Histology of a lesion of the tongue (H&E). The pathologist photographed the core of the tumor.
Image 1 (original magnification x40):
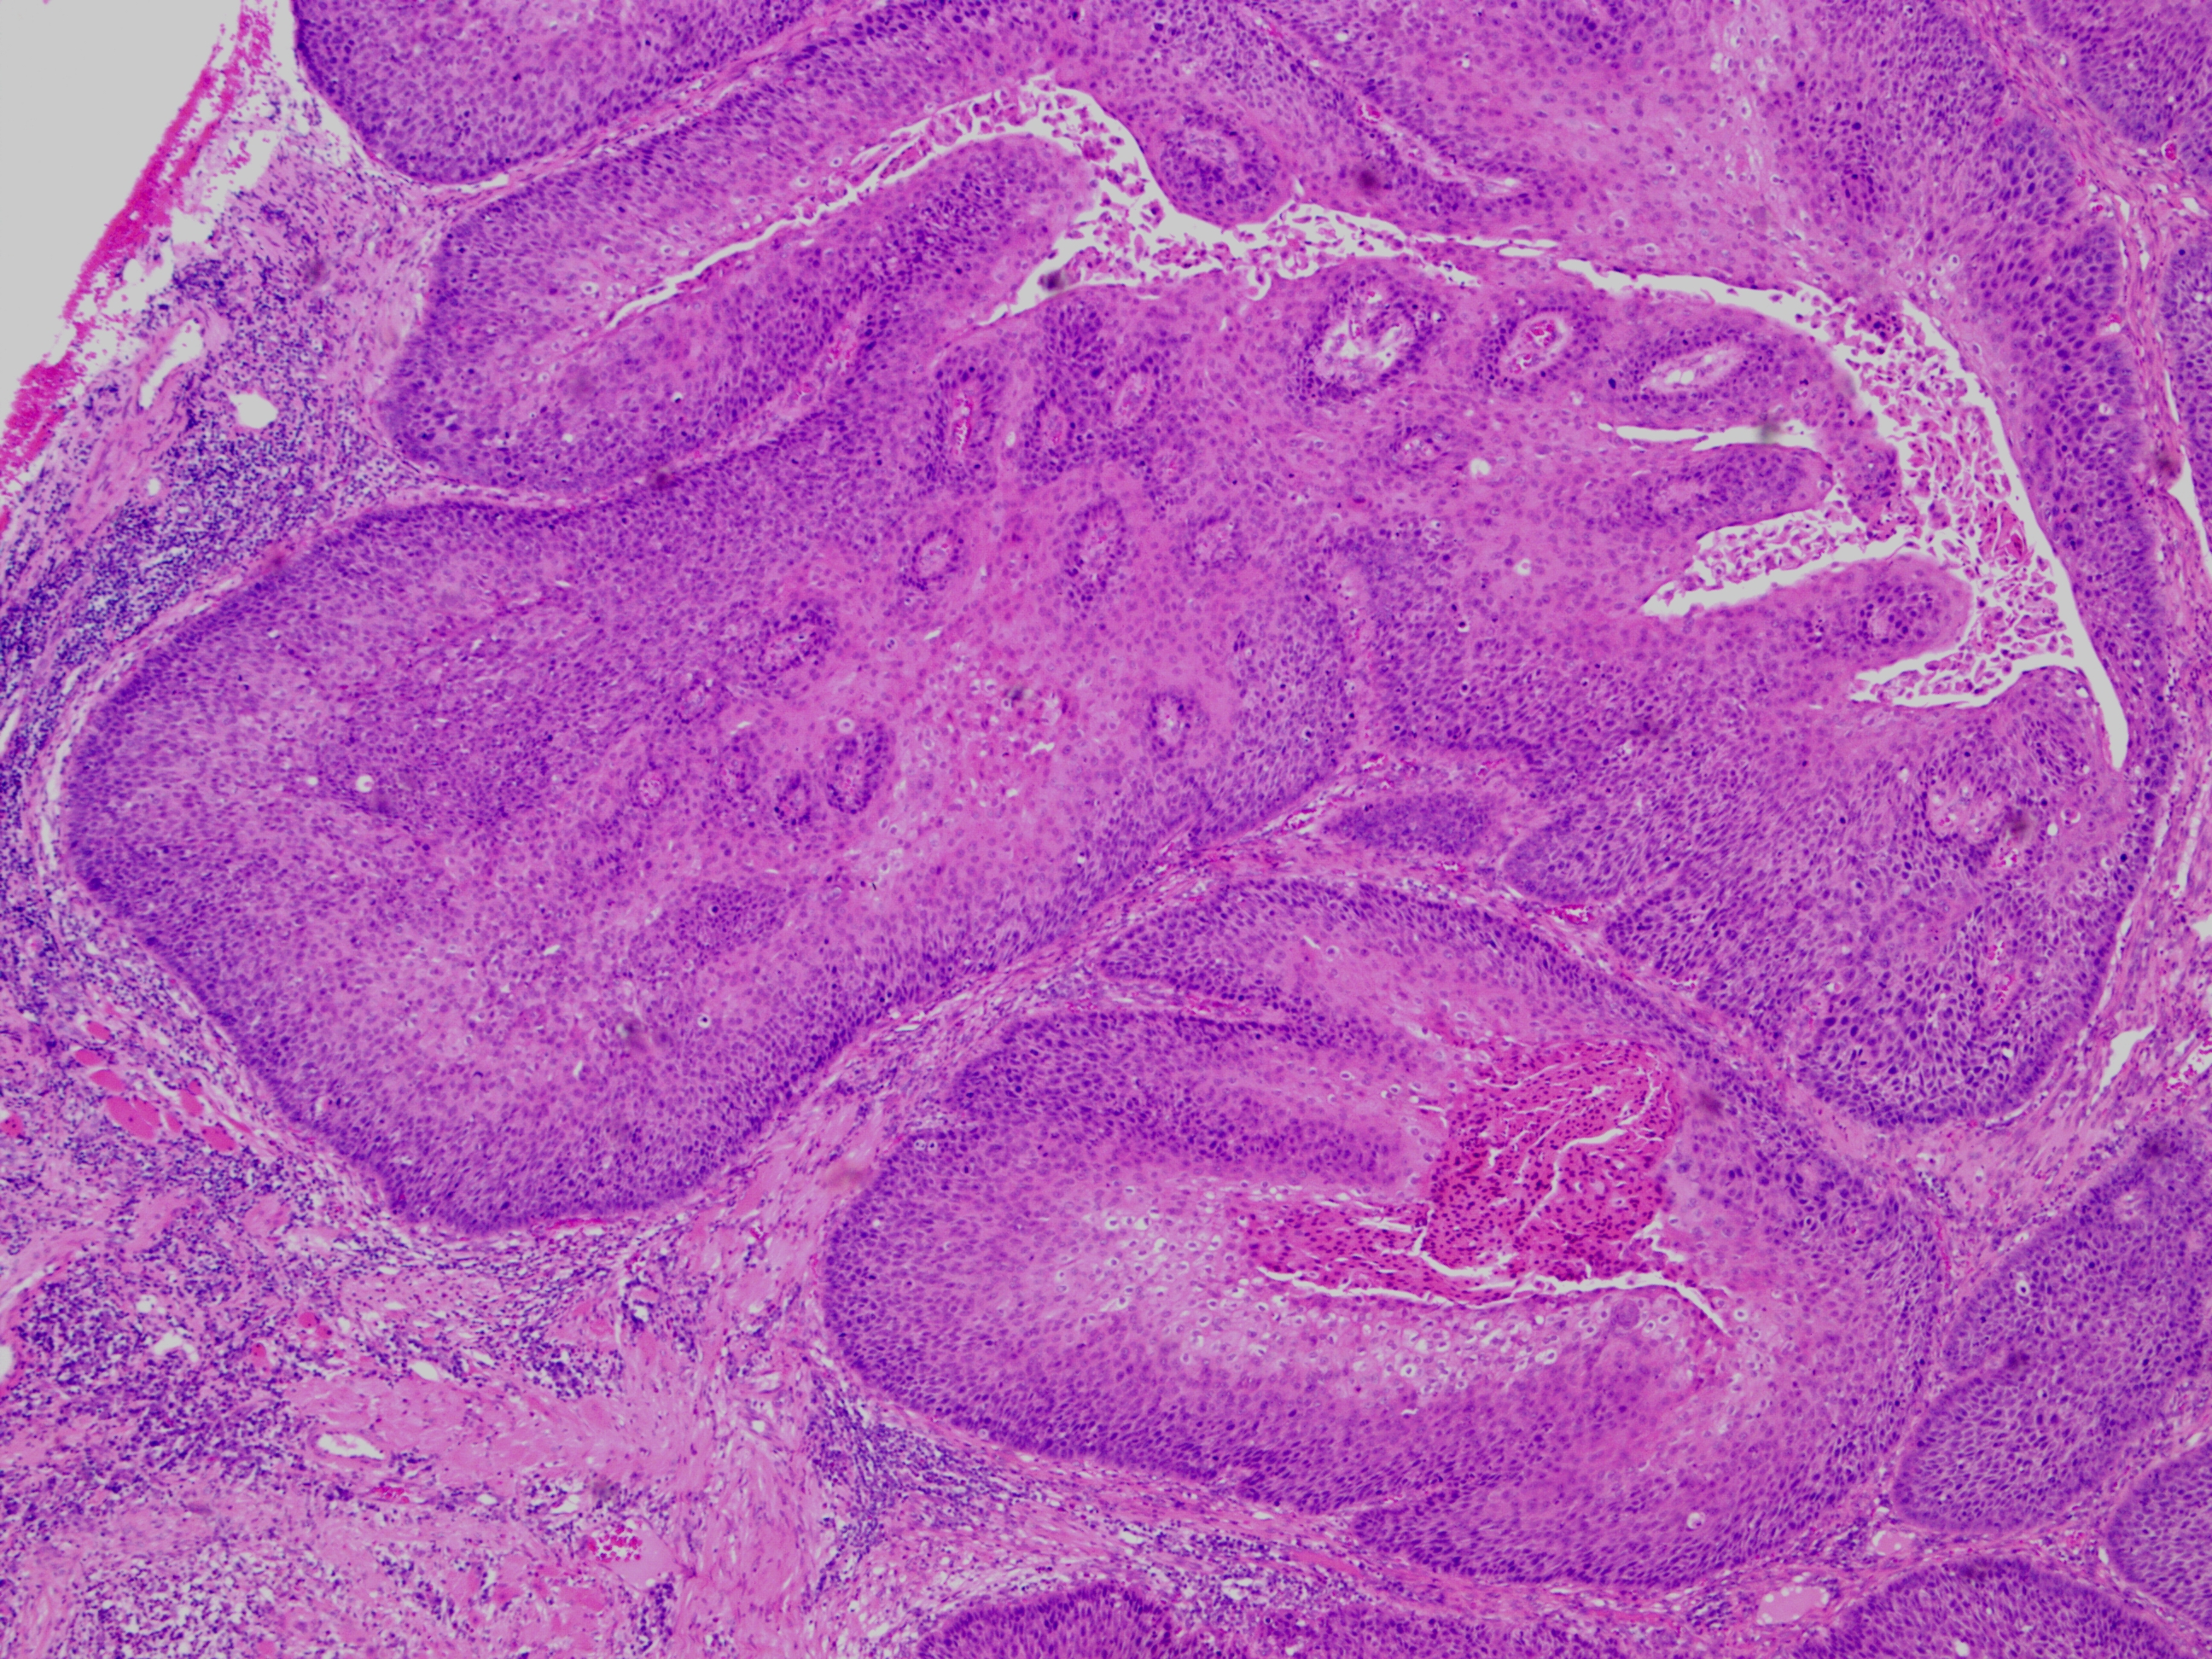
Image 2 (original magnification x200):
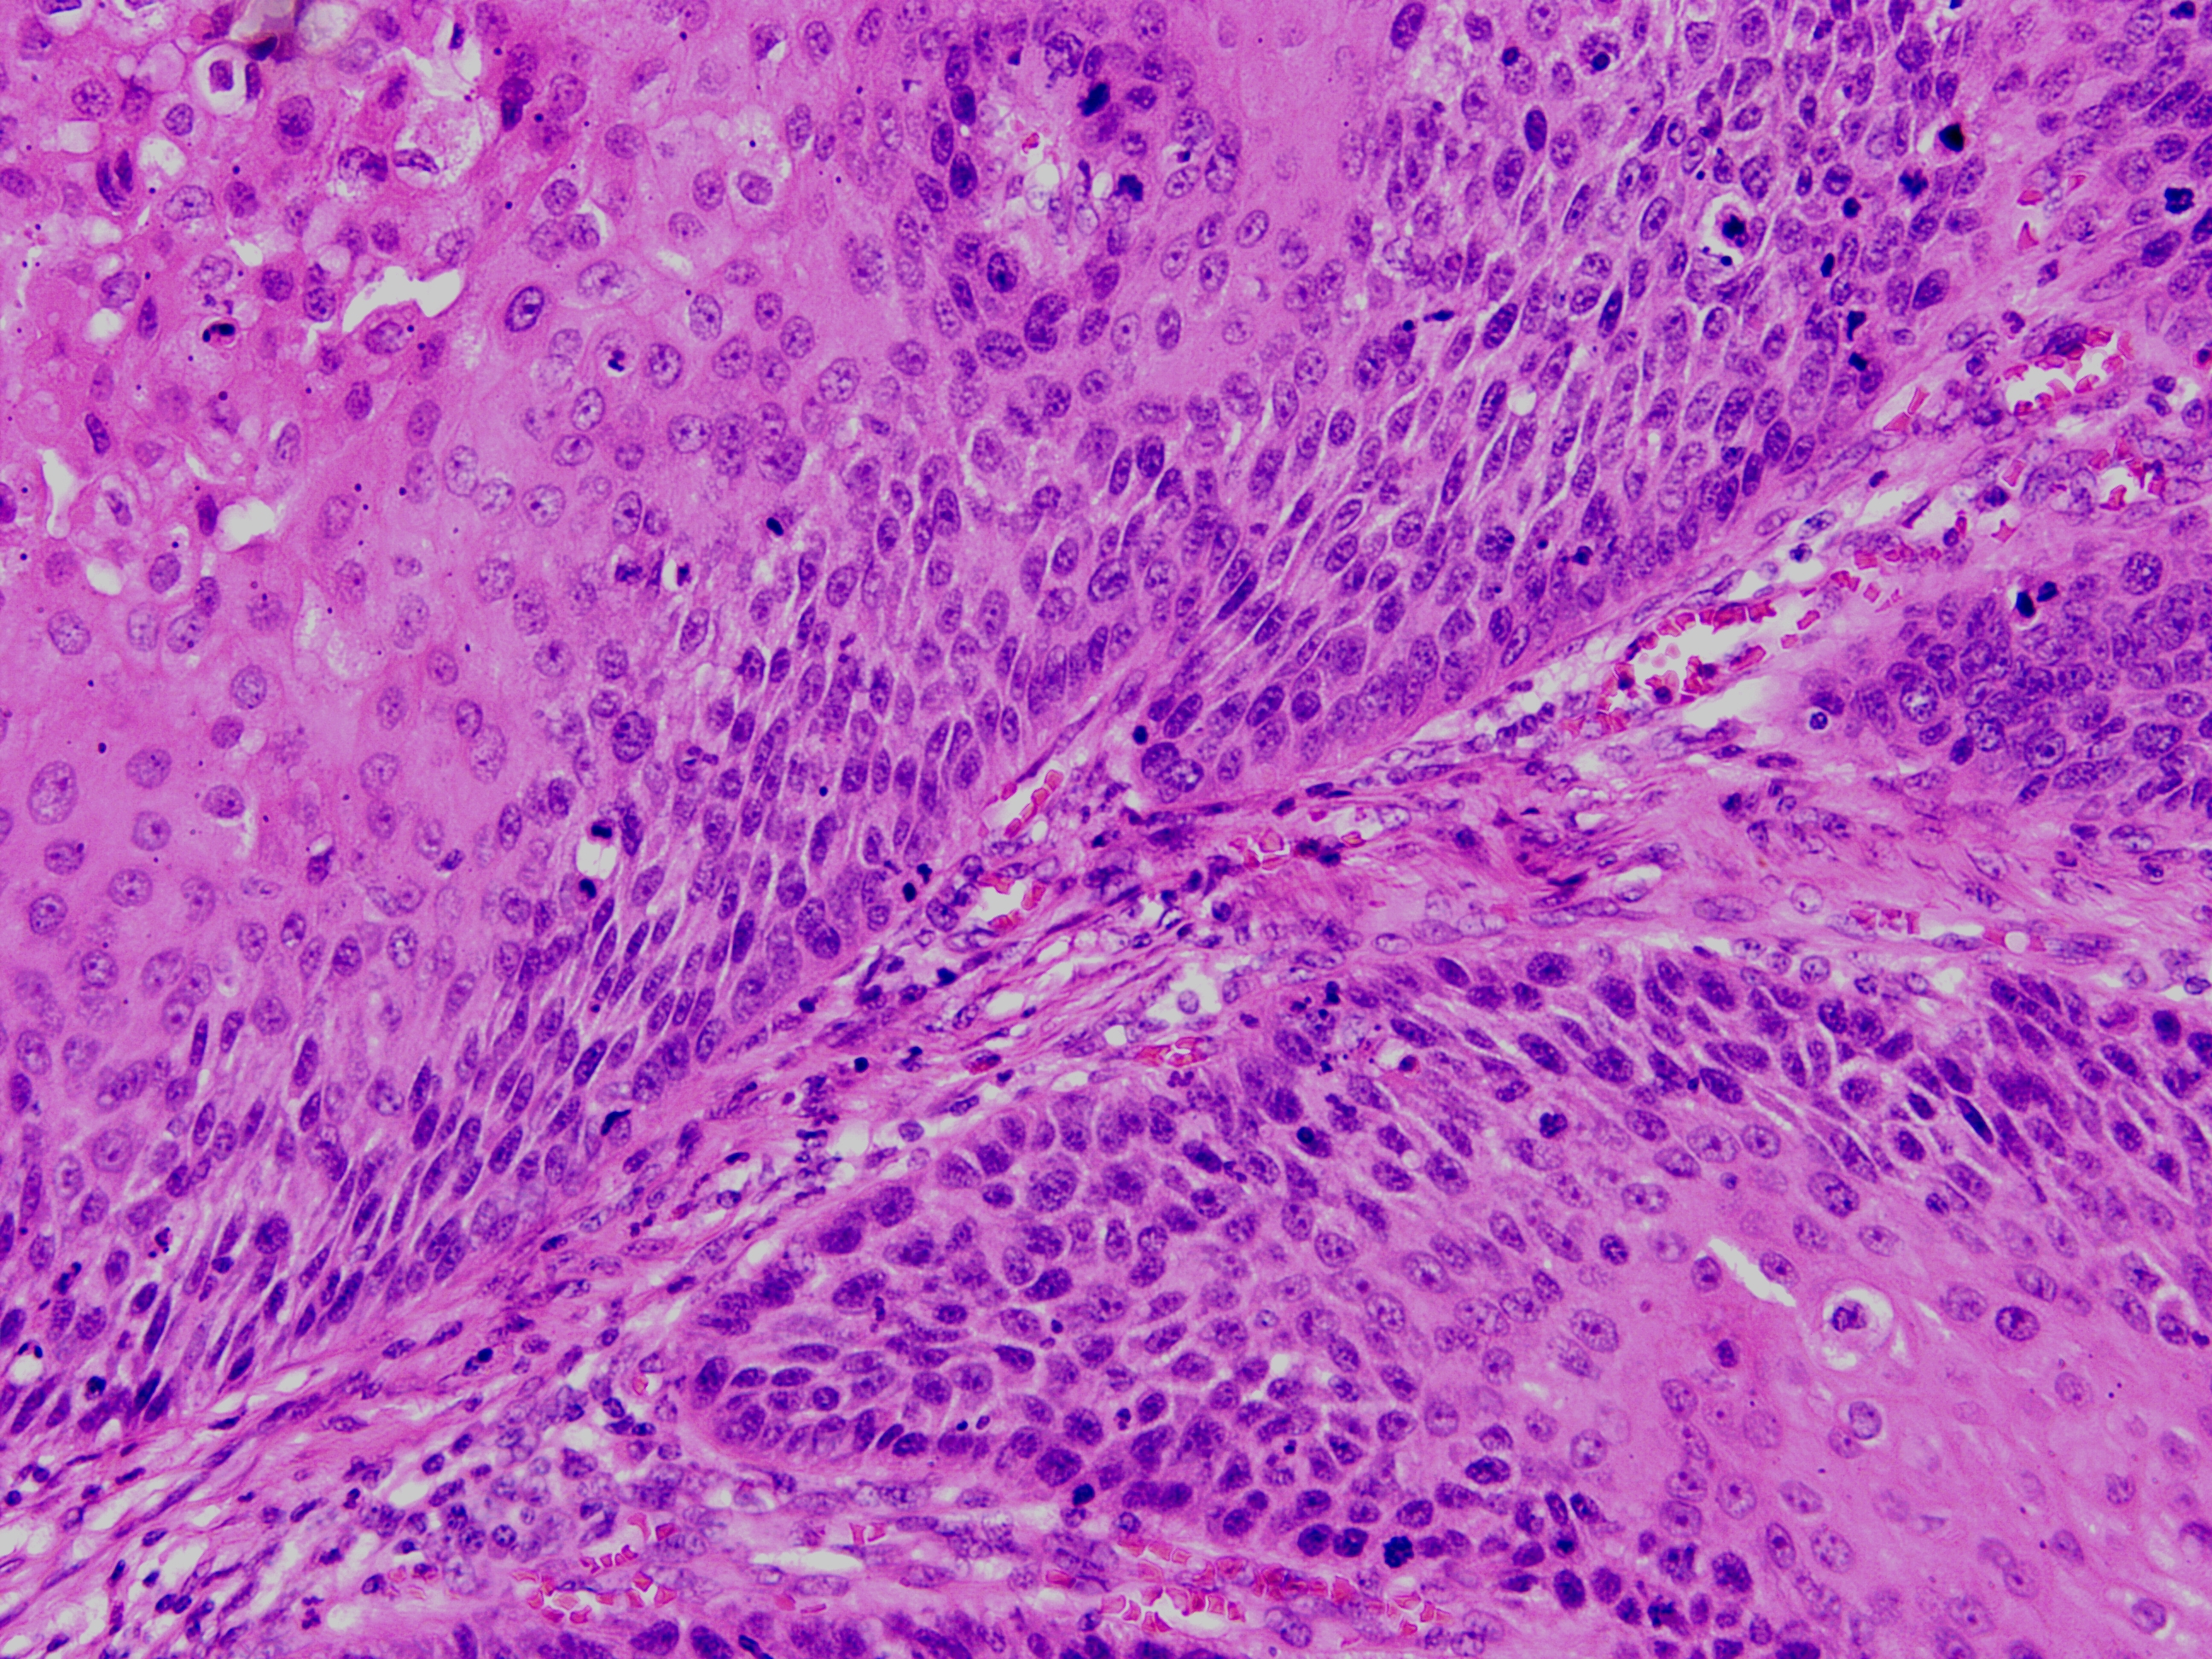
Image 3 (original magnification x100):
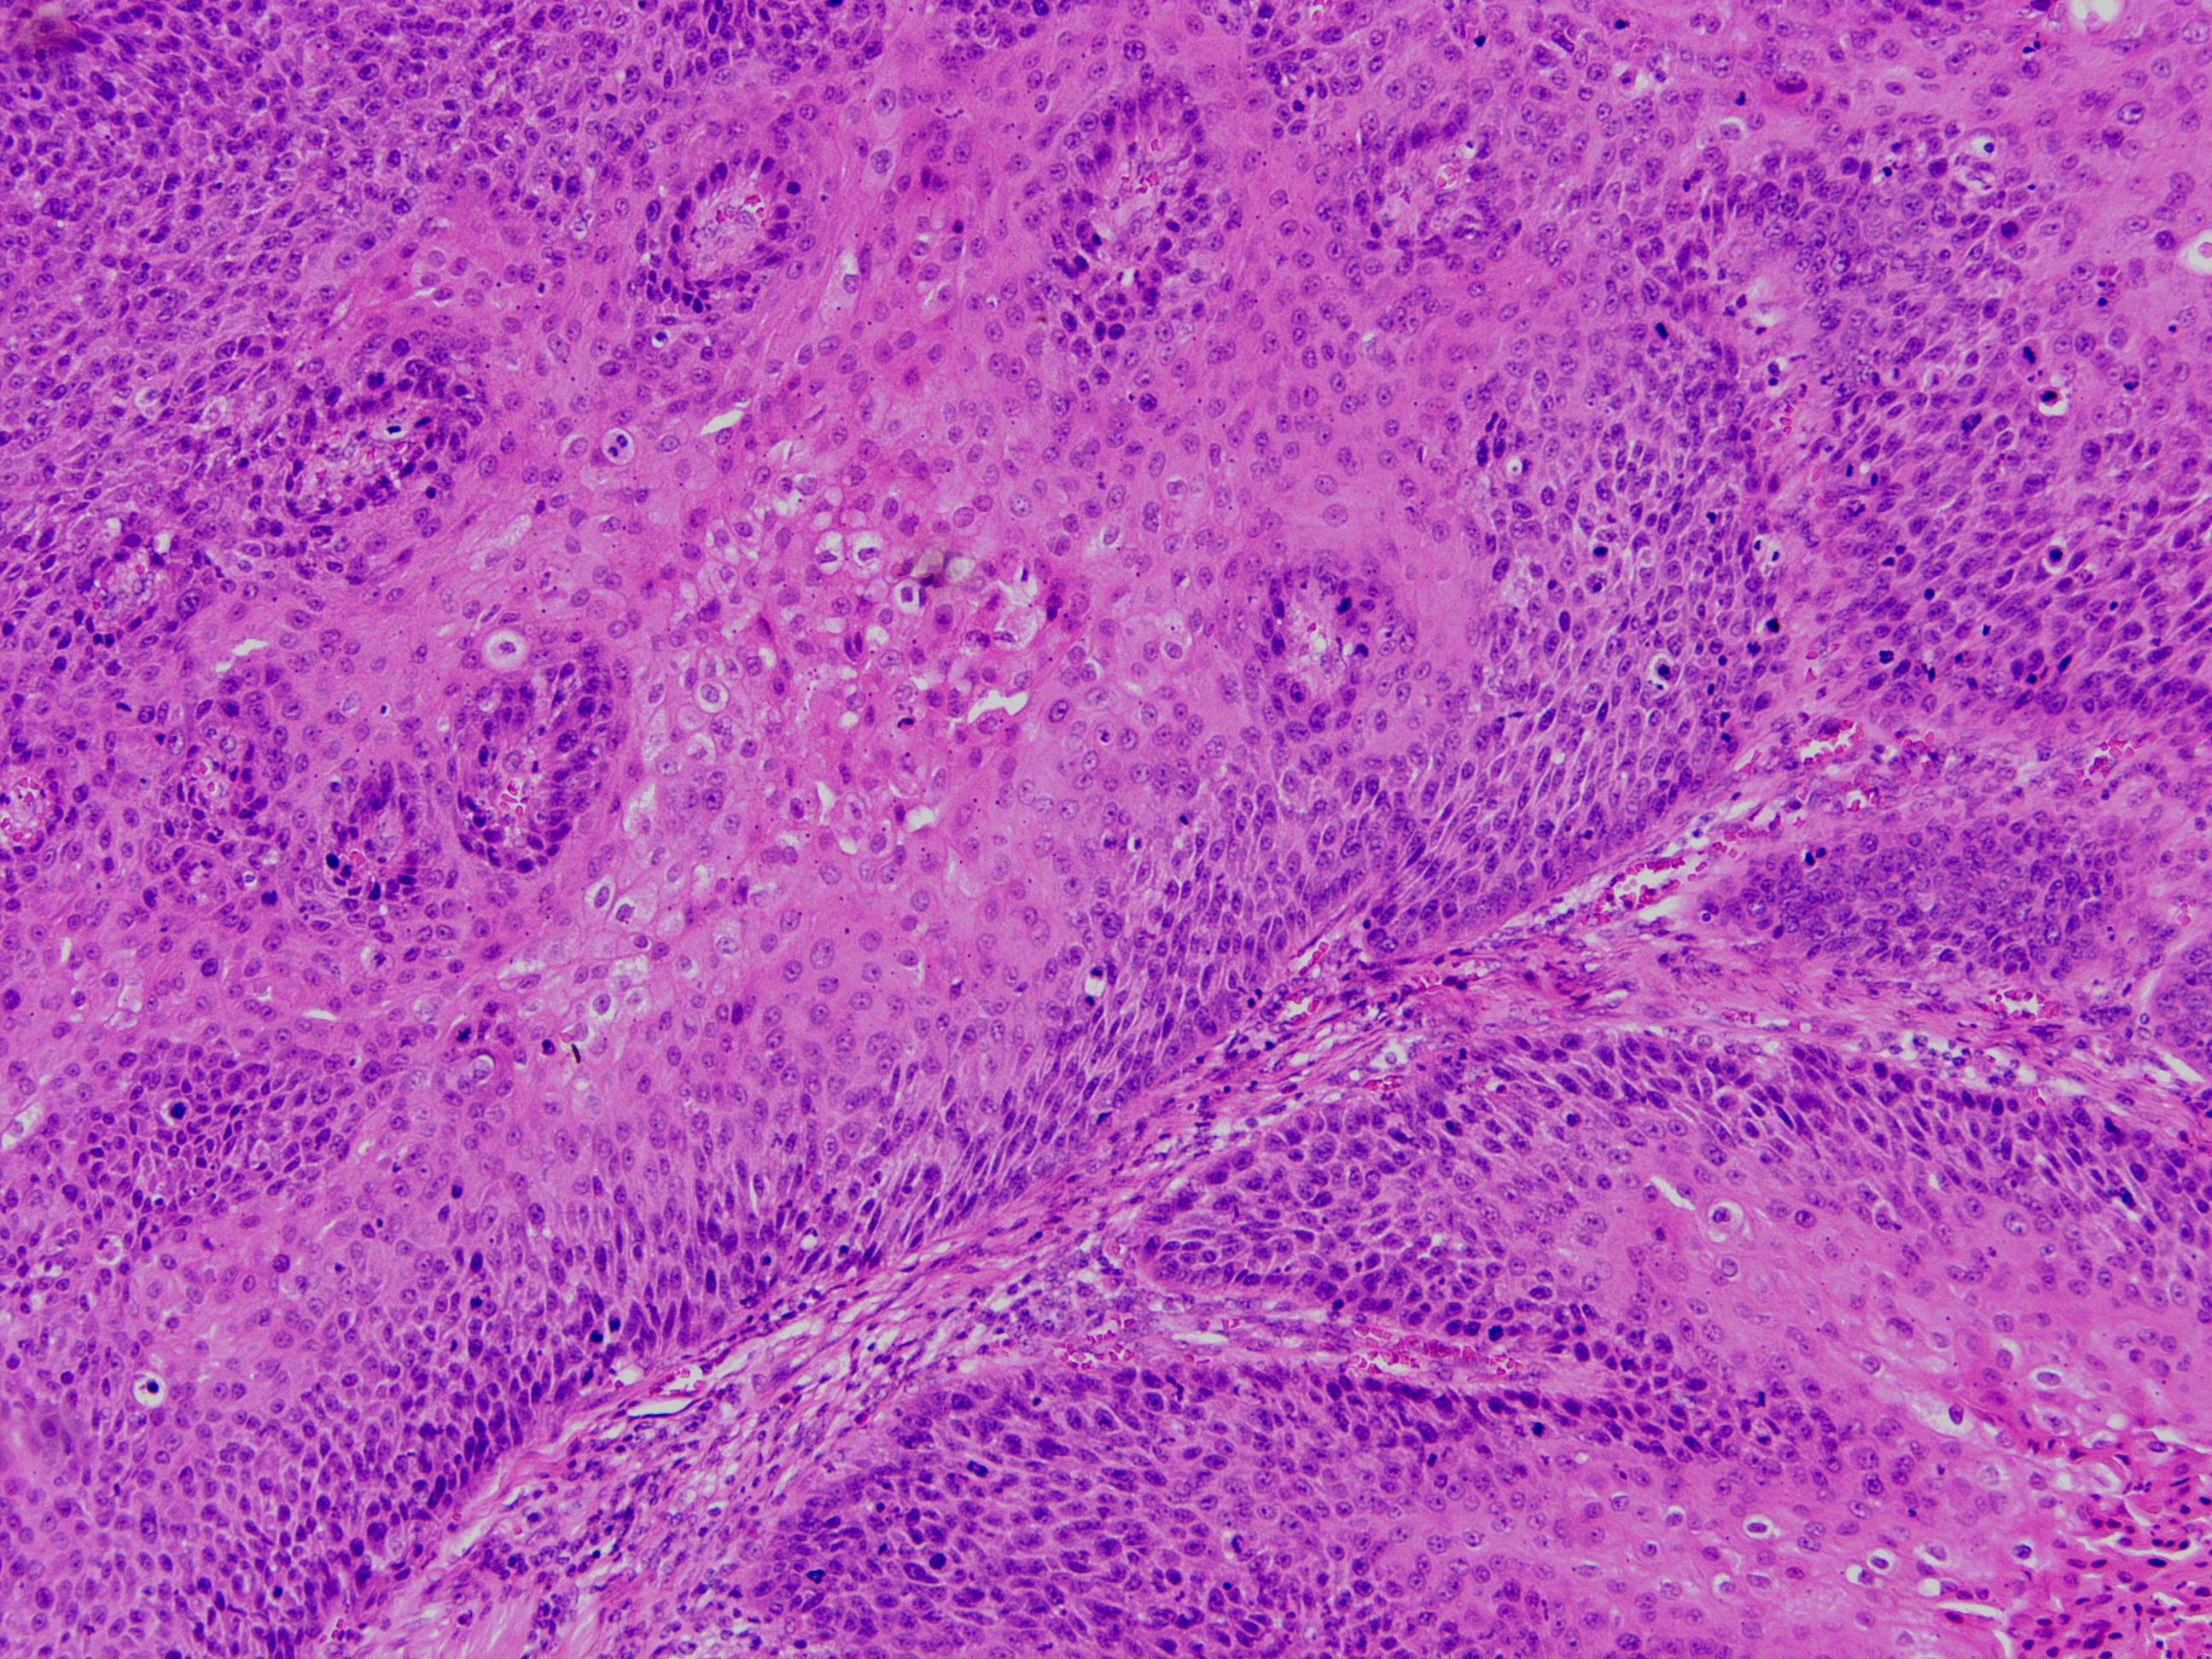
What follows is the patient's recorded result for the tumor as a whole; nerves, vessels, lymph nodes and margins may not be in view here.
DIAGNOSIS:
Oral squamous cell carcinoma, well differentiated.
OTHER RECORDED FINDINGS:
There is no record of intravascular tumor emboli, perineural invasion or regional lymph node metastasis. The resection margin was recorded as clear of tumor.